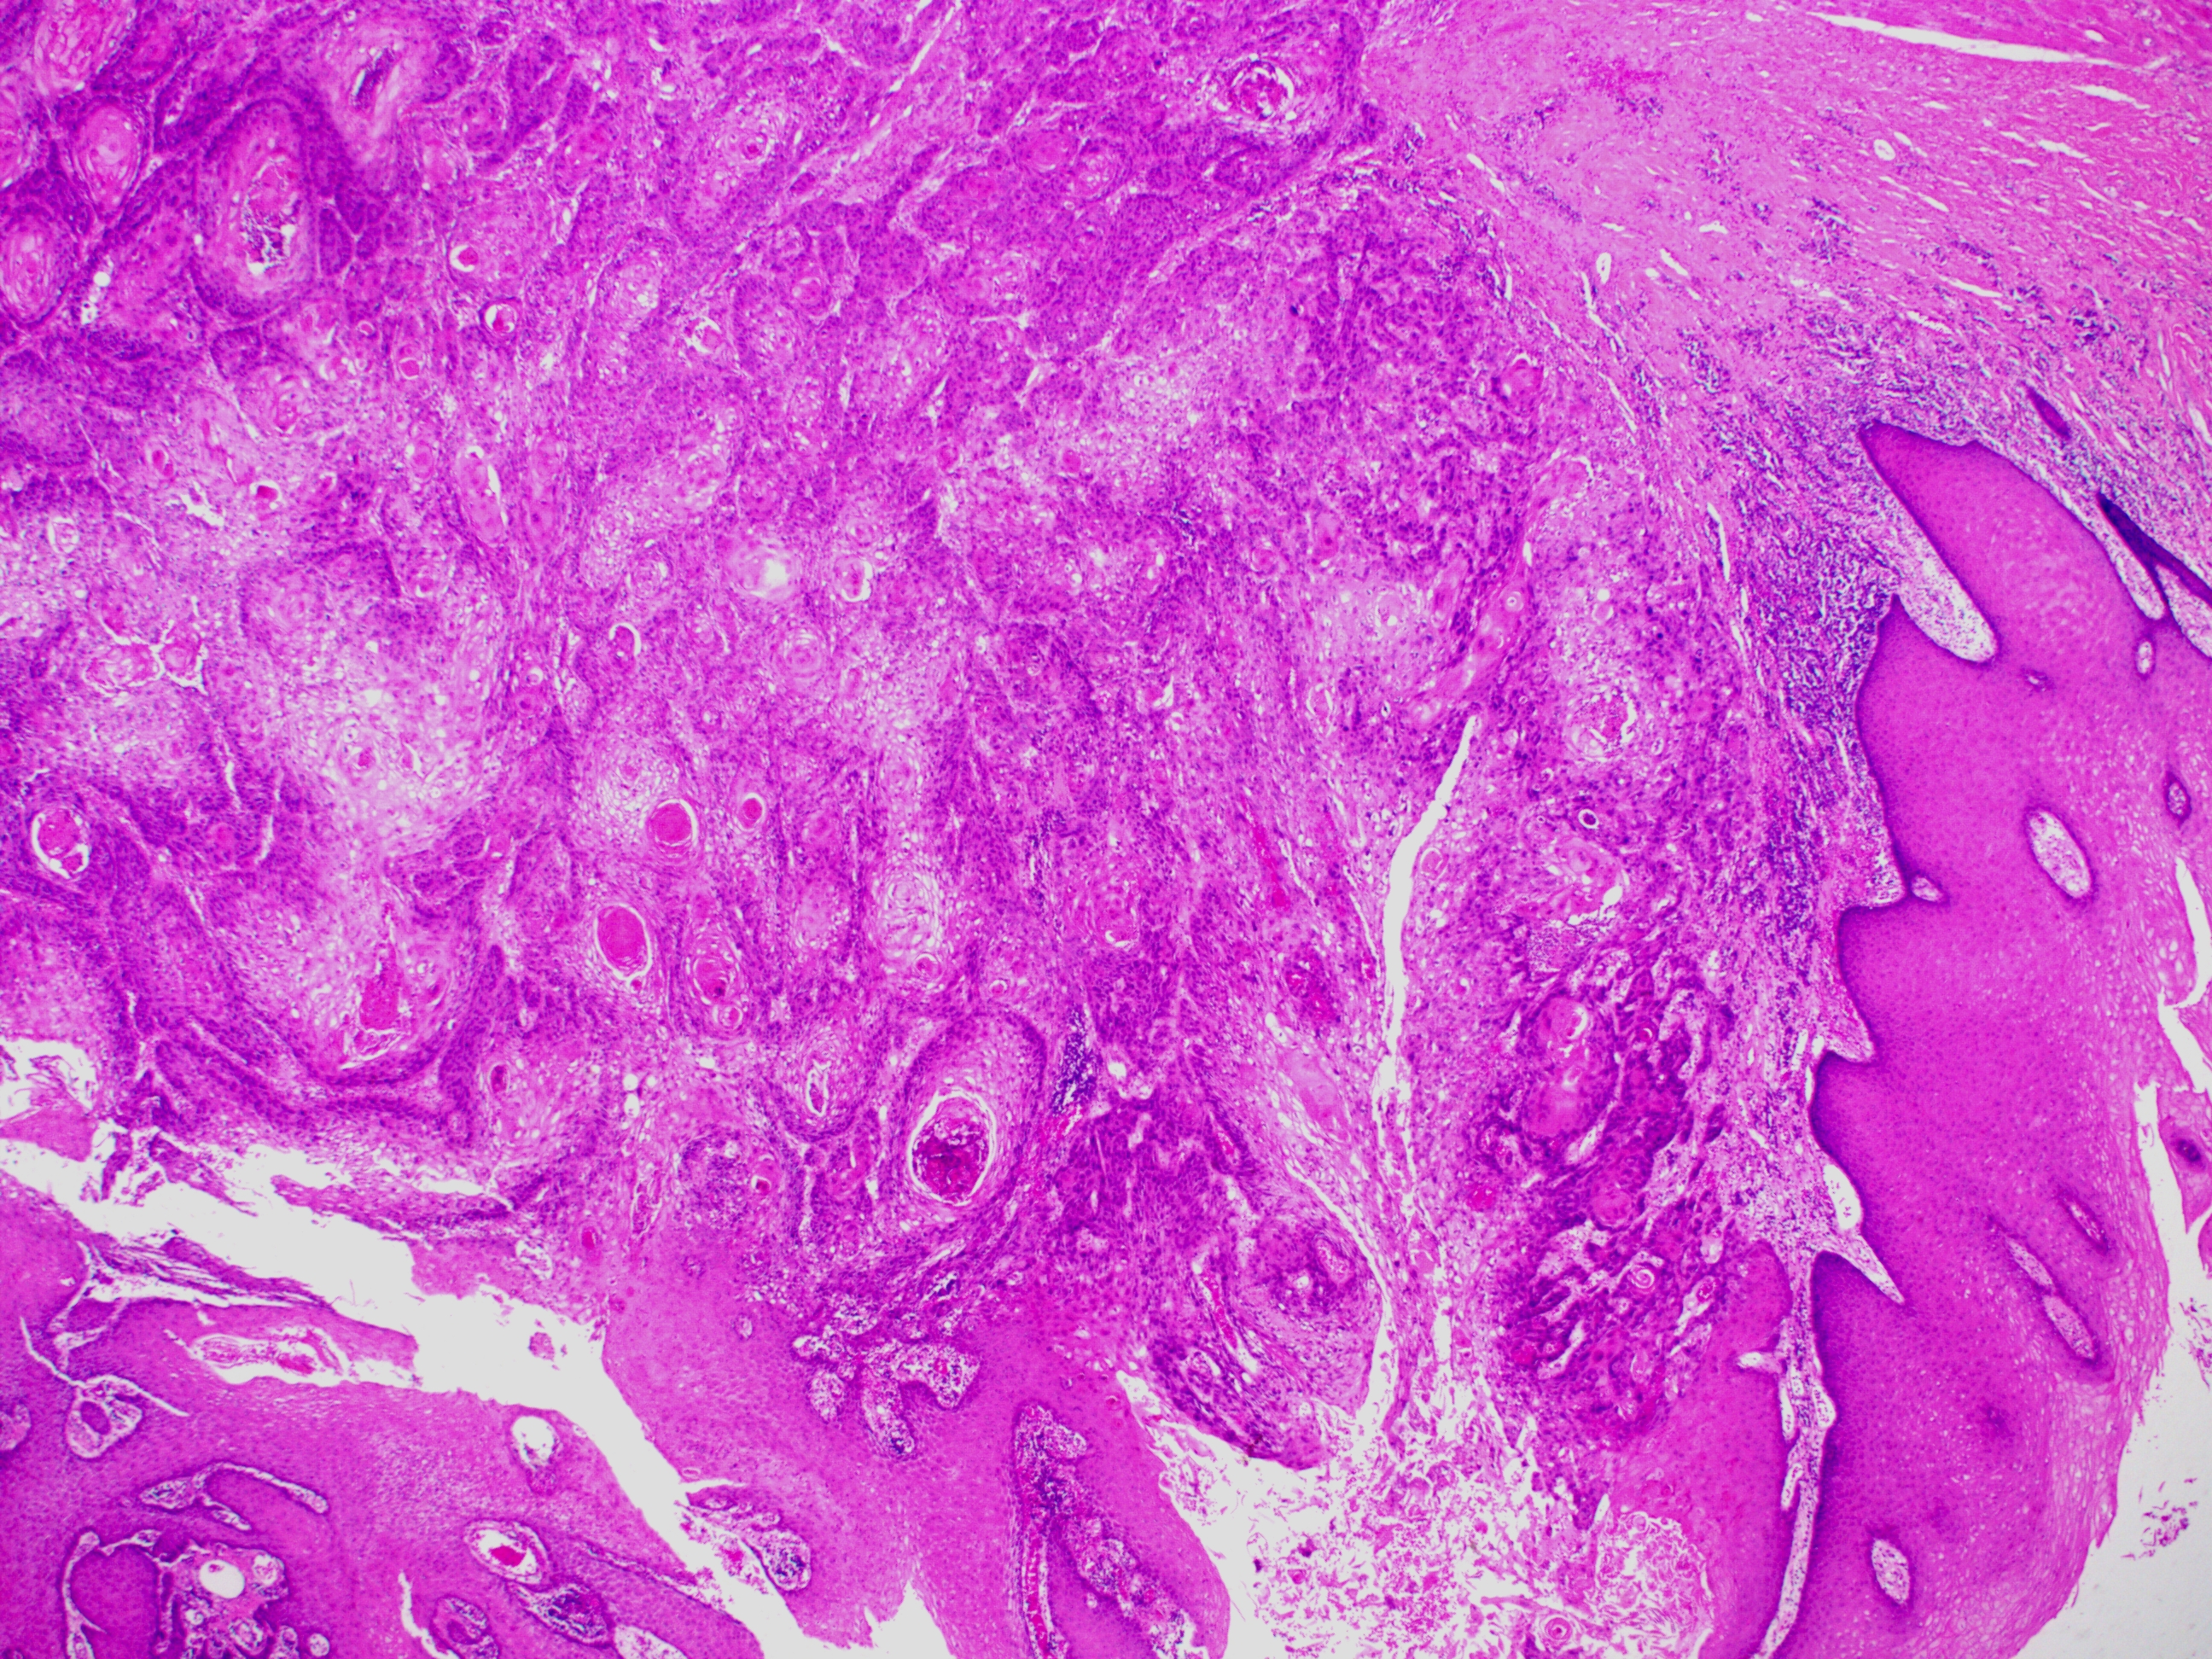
(H&E, original magnification x20)
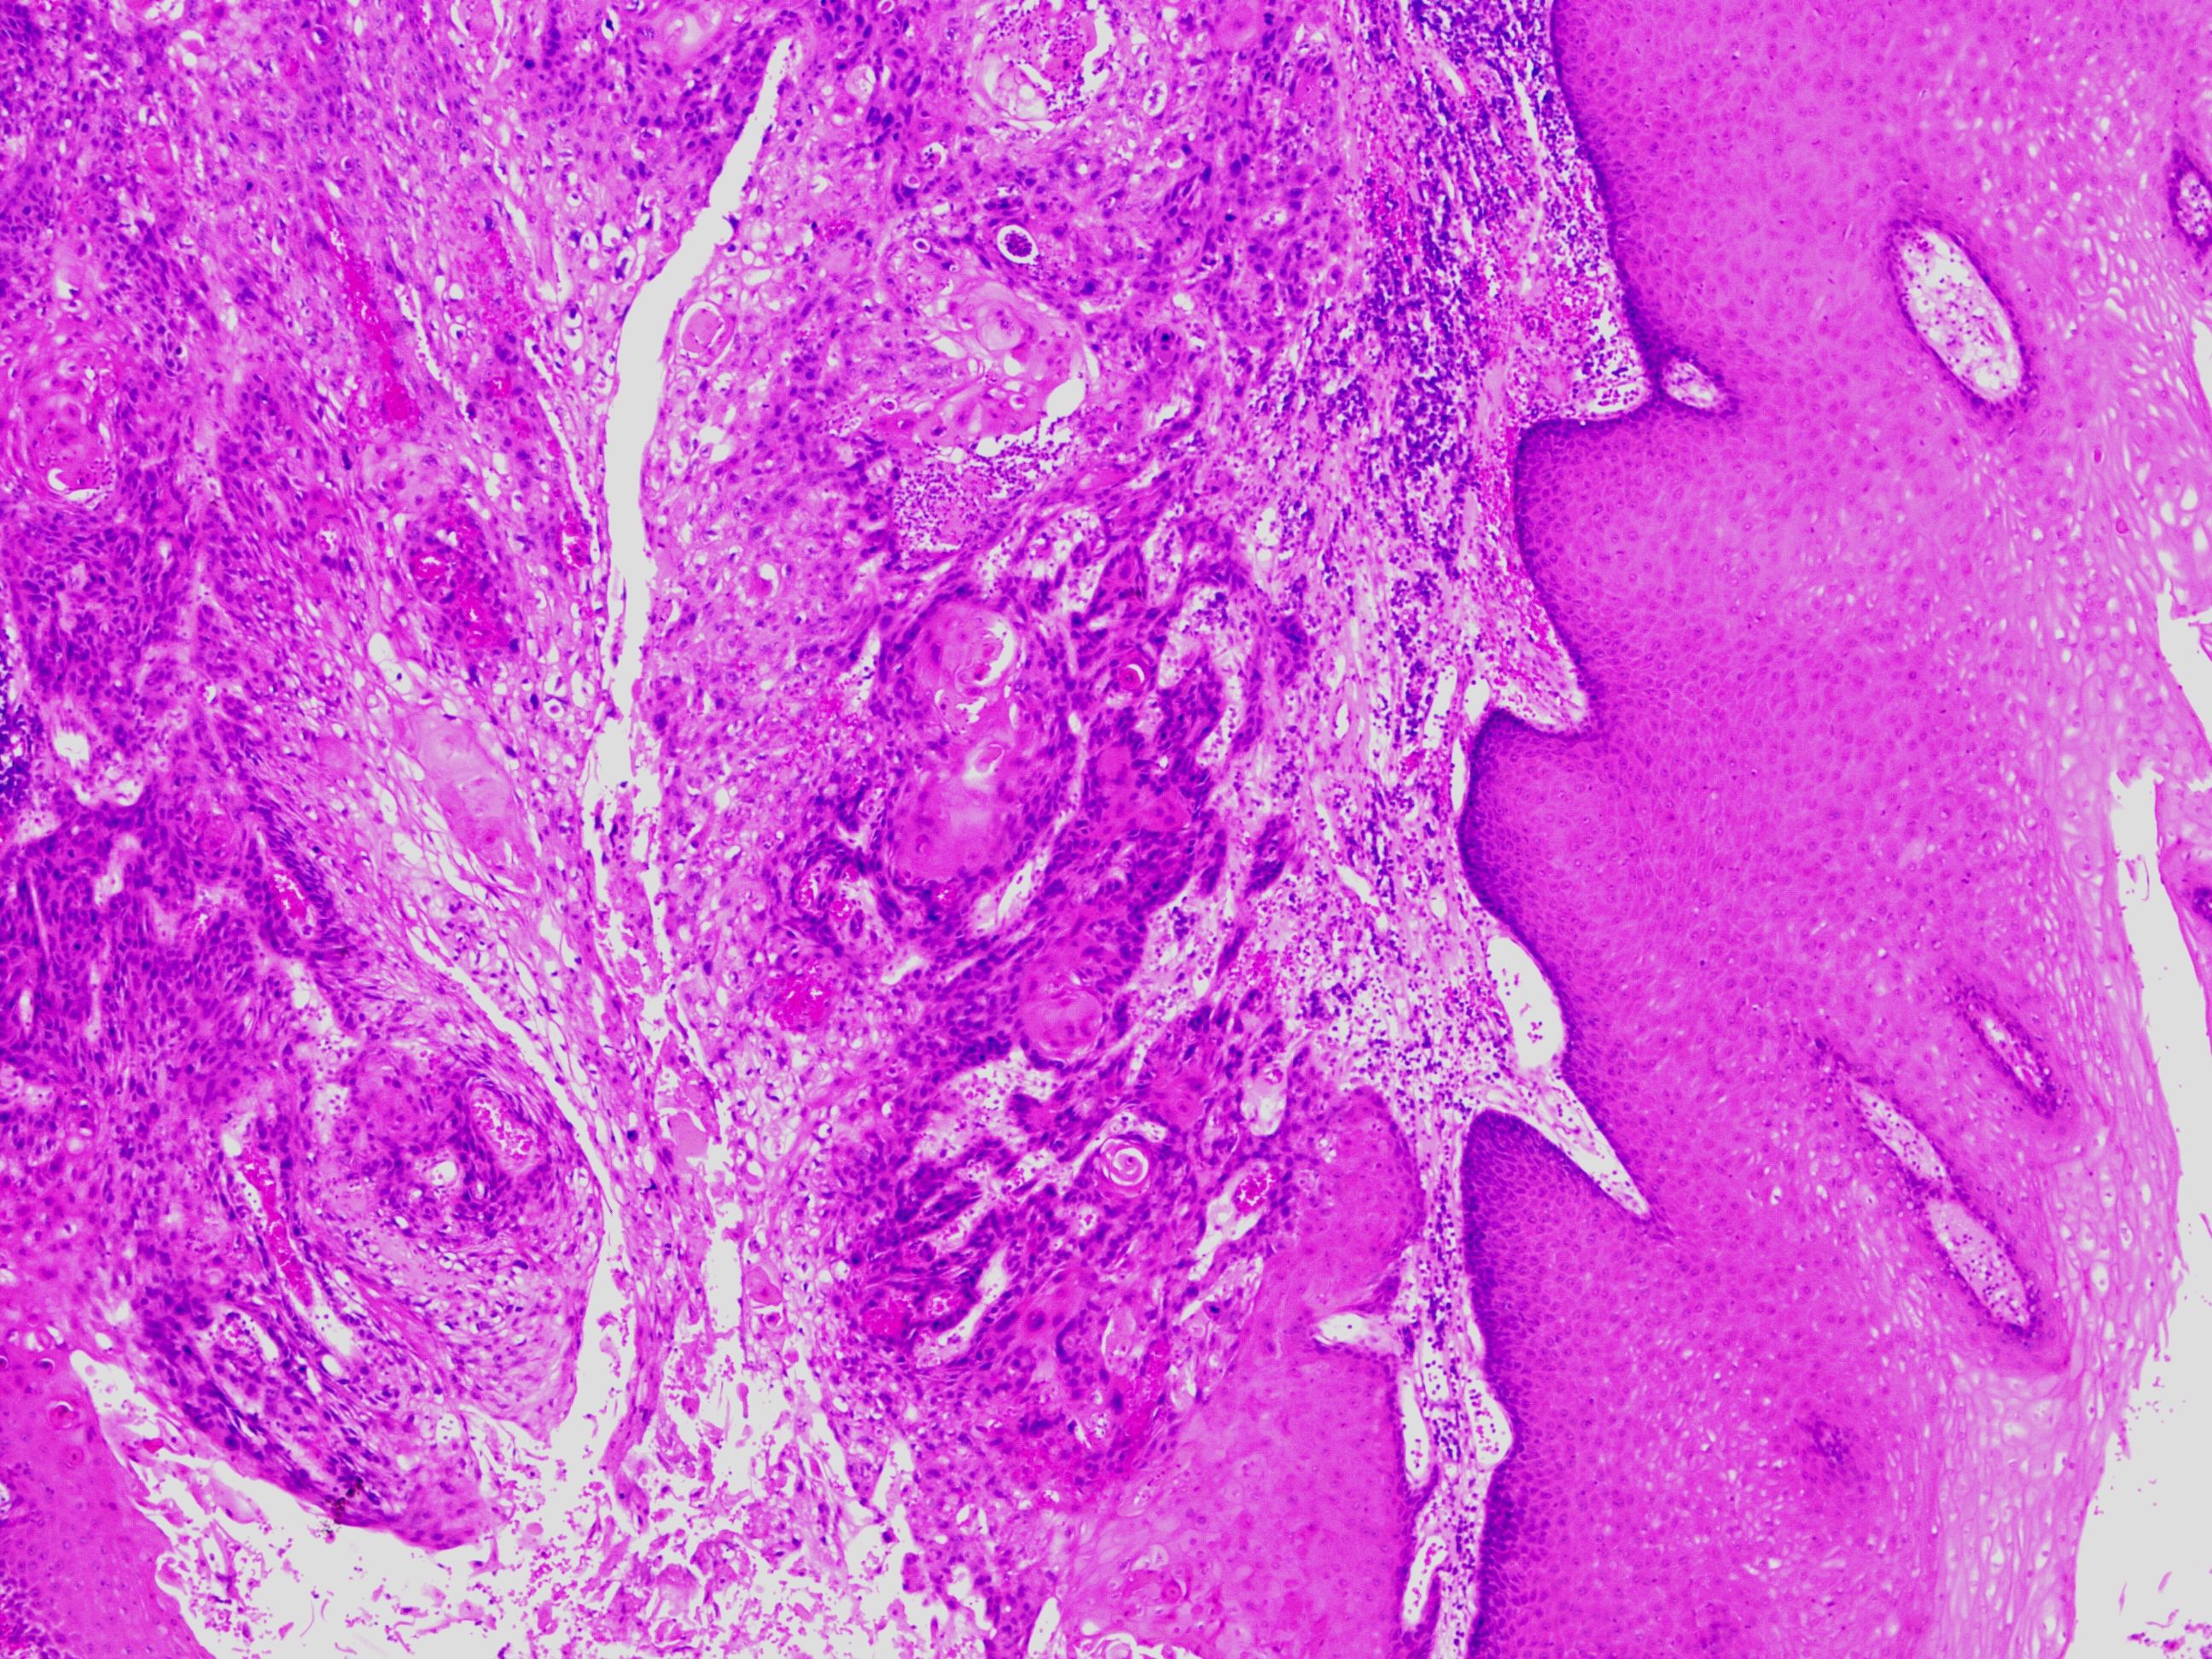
(H&E, original magnification x40)
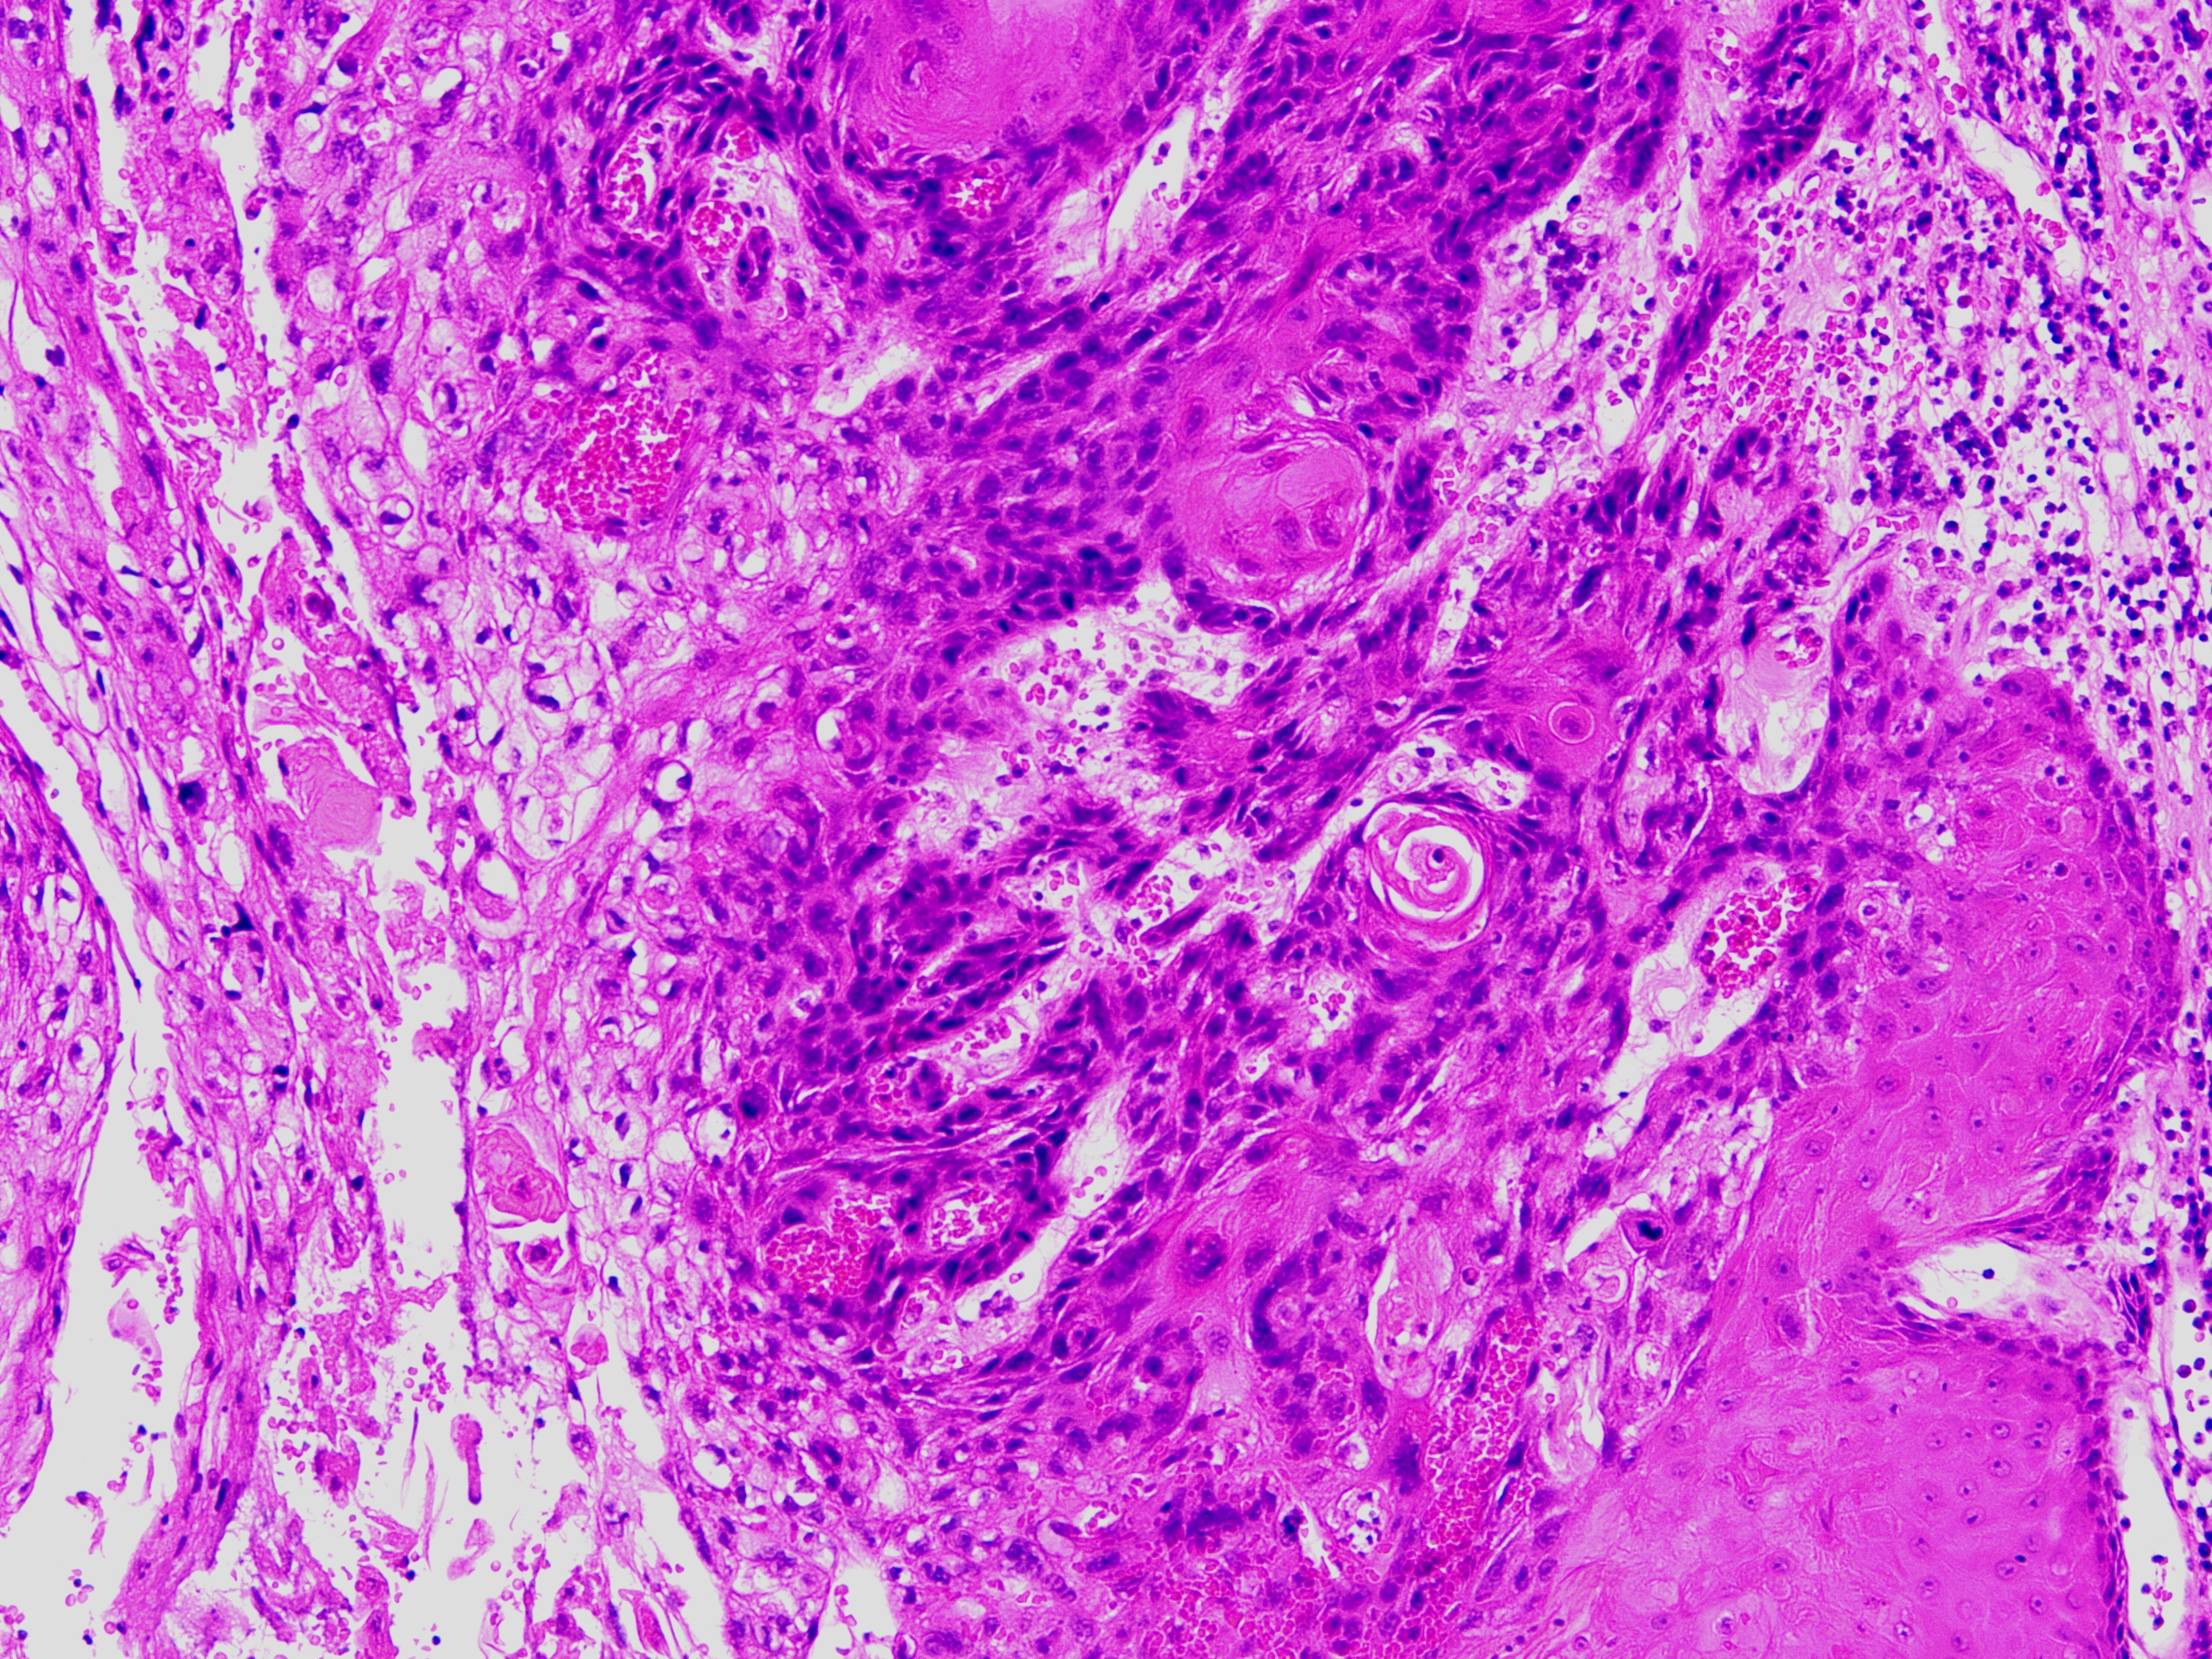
(H&E, original magnification x100)
H&E-stained tissue from a patient who had surgery for a lesion of the oropharynx or palate. The photos show the lesion.
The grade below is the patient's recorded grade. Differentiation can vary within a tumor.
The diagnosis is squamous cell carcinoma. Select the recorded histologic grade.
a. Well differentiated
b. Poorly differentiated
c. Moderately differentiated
Answer: c. Moderately differentiated.